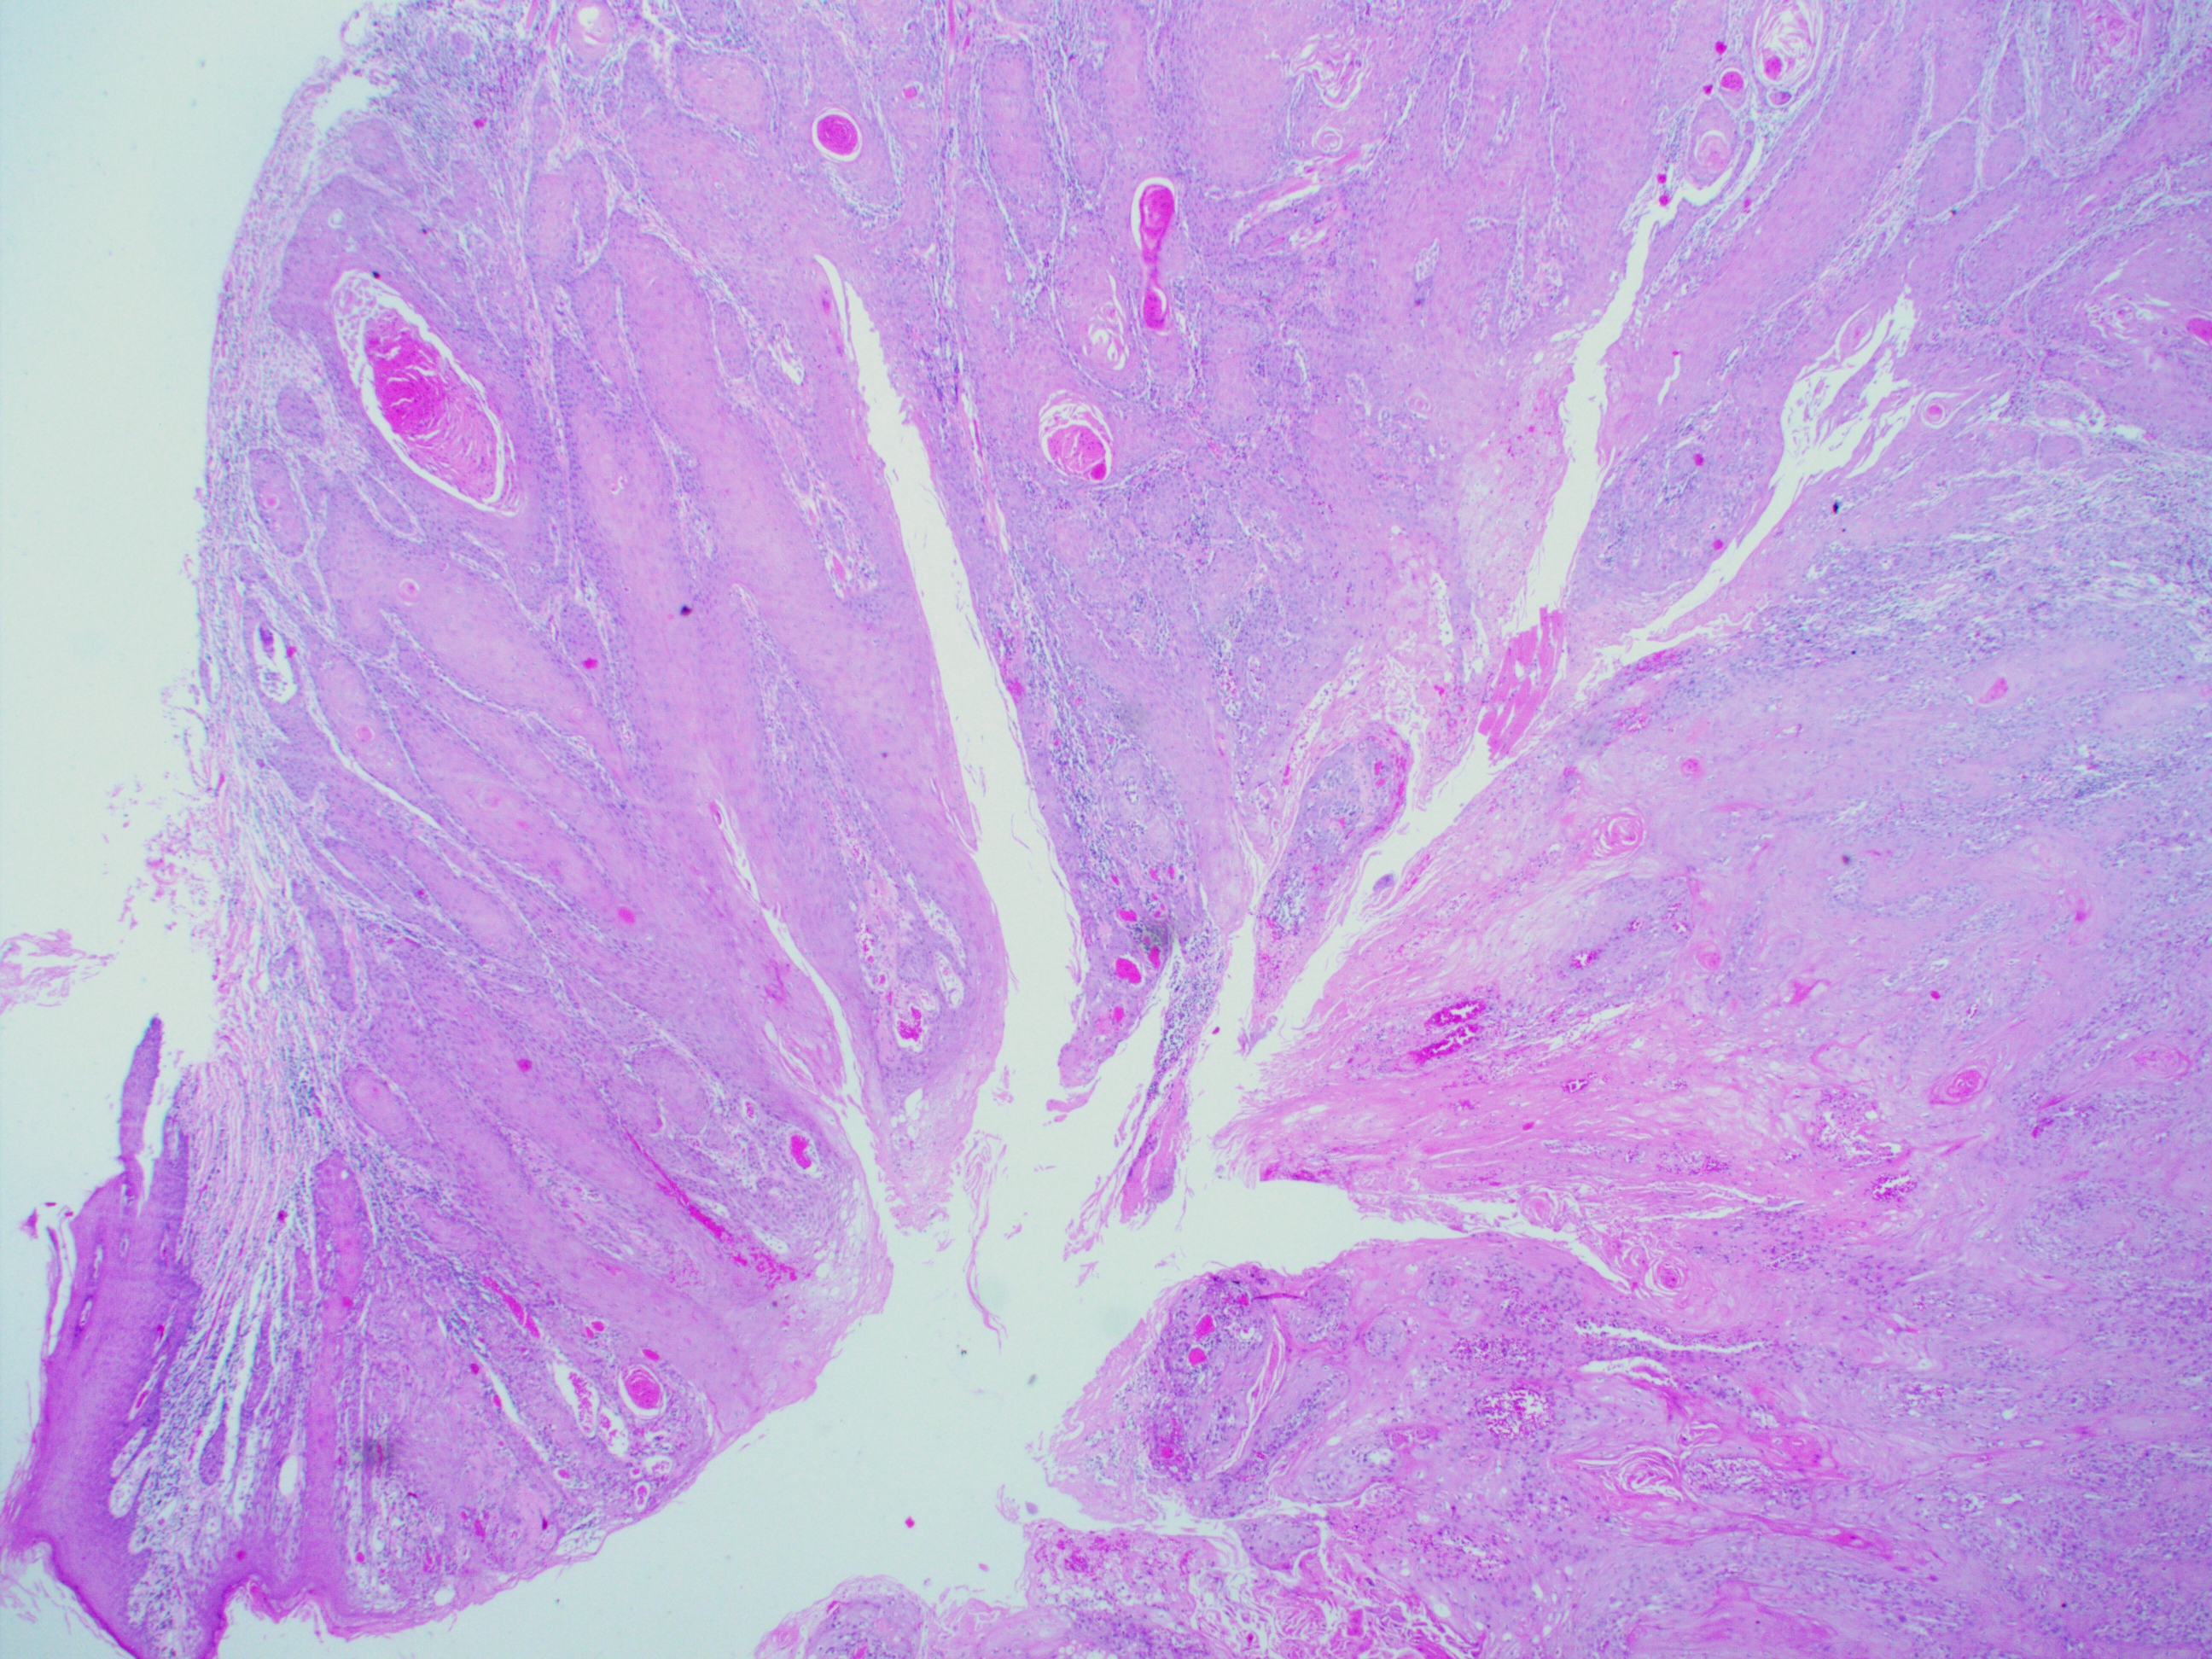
(H&E, 2x objective)
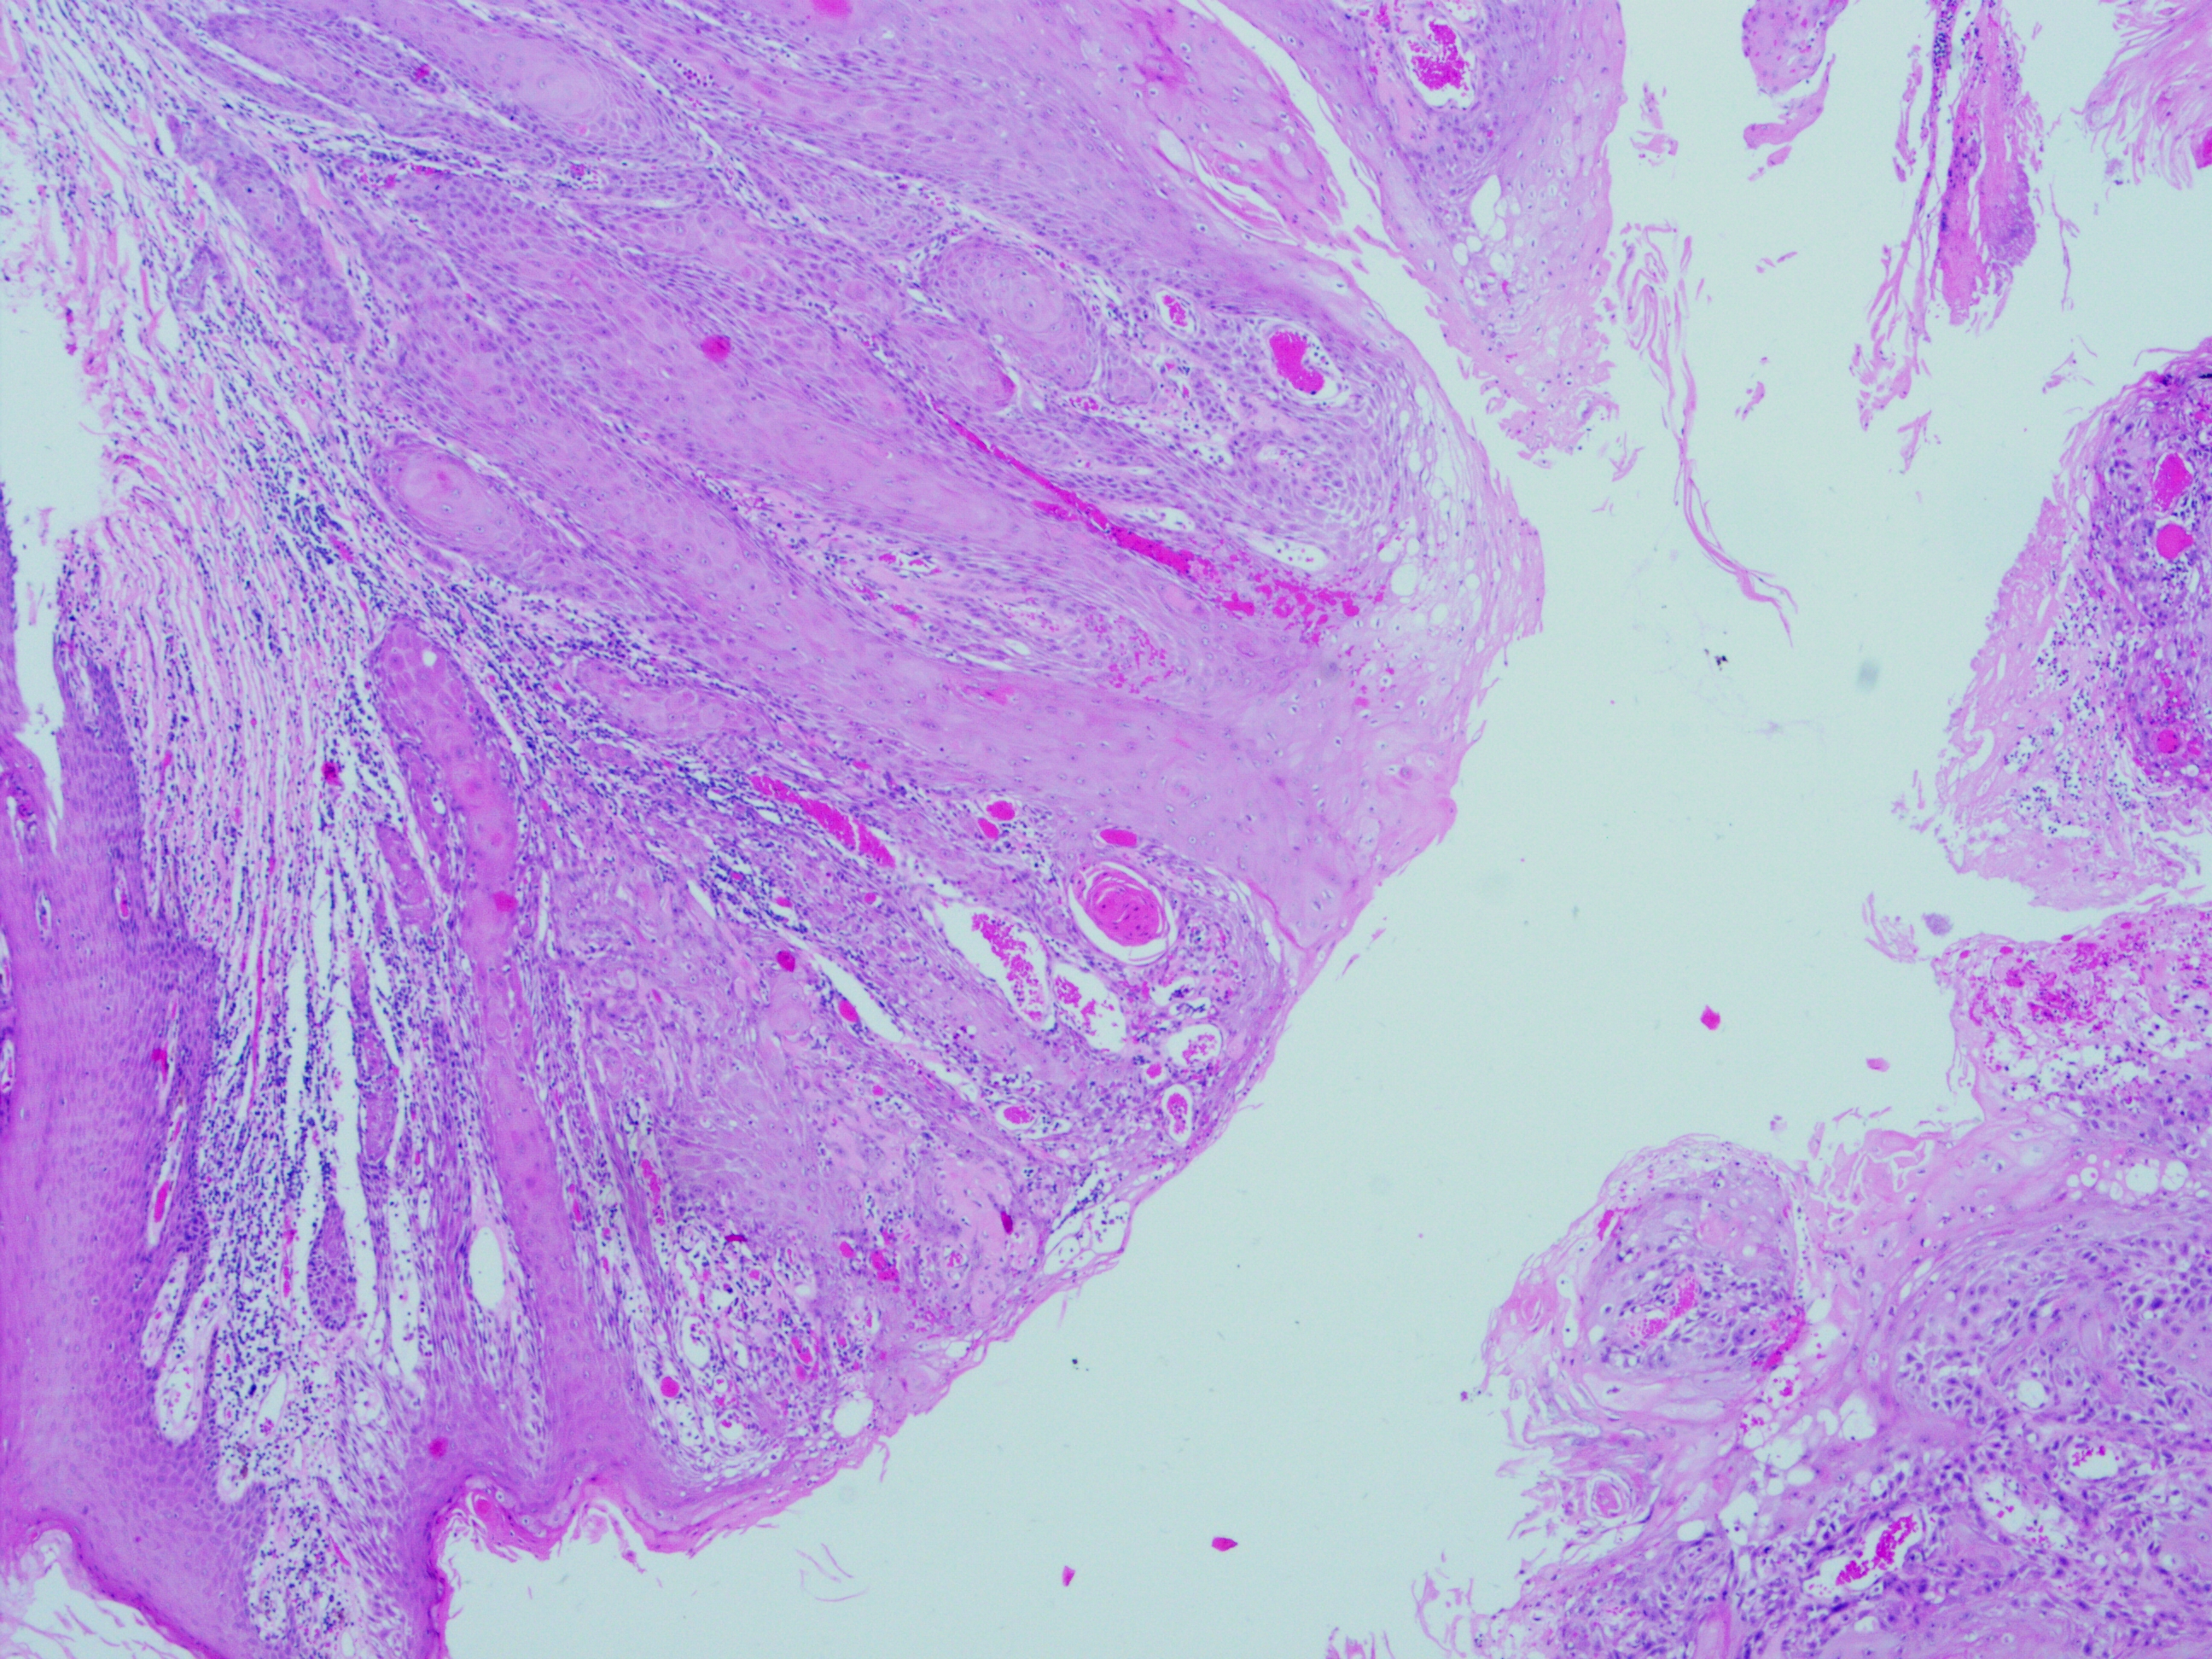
(H&E, 4x objective)
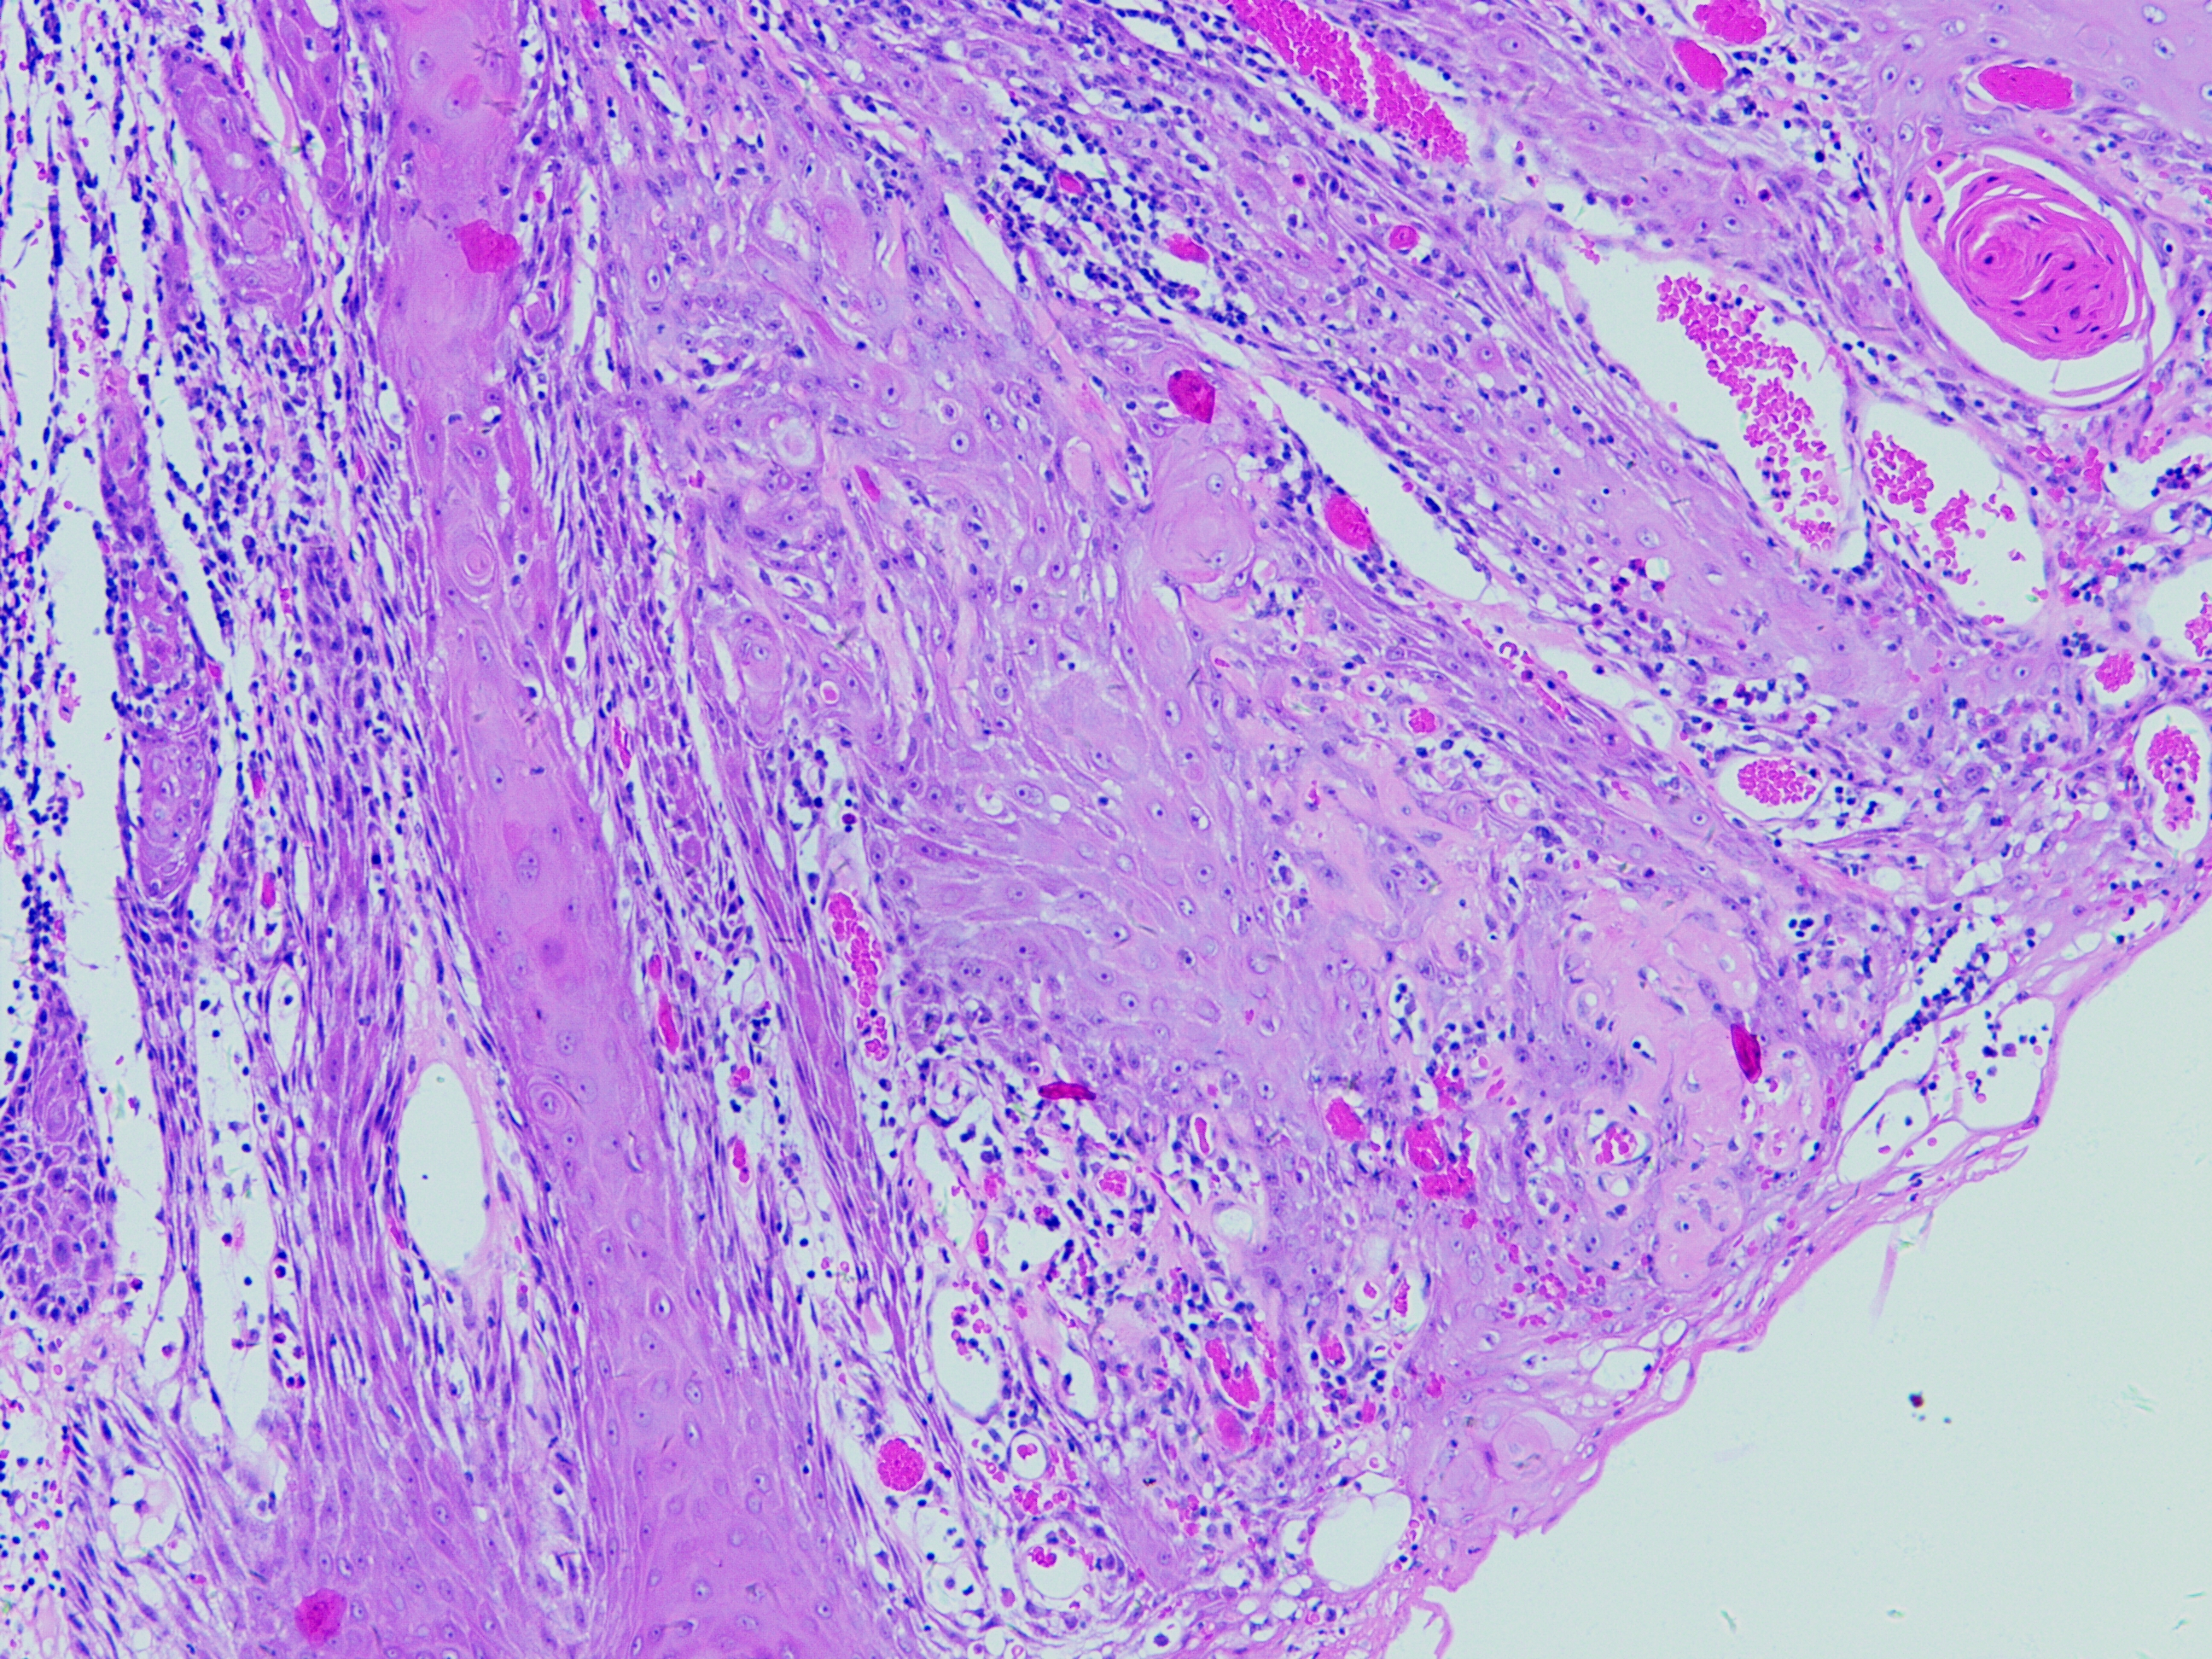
(H&E, 10x objective)
H&E section from the gingiva or jaw showing the lesion.
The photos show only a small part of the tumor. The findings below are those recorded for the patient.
{
  "diagnosis": "oral squamous cell carcinoma",
  "differentiation": "moderately differentiated",
  "recorded_in_chart": {
    "vascular_invasion": false,
    "perineural_invasion": false,
    "lymph_node_metastasis": false,
    "surgical_margin": "clear of tumor"
  }
}